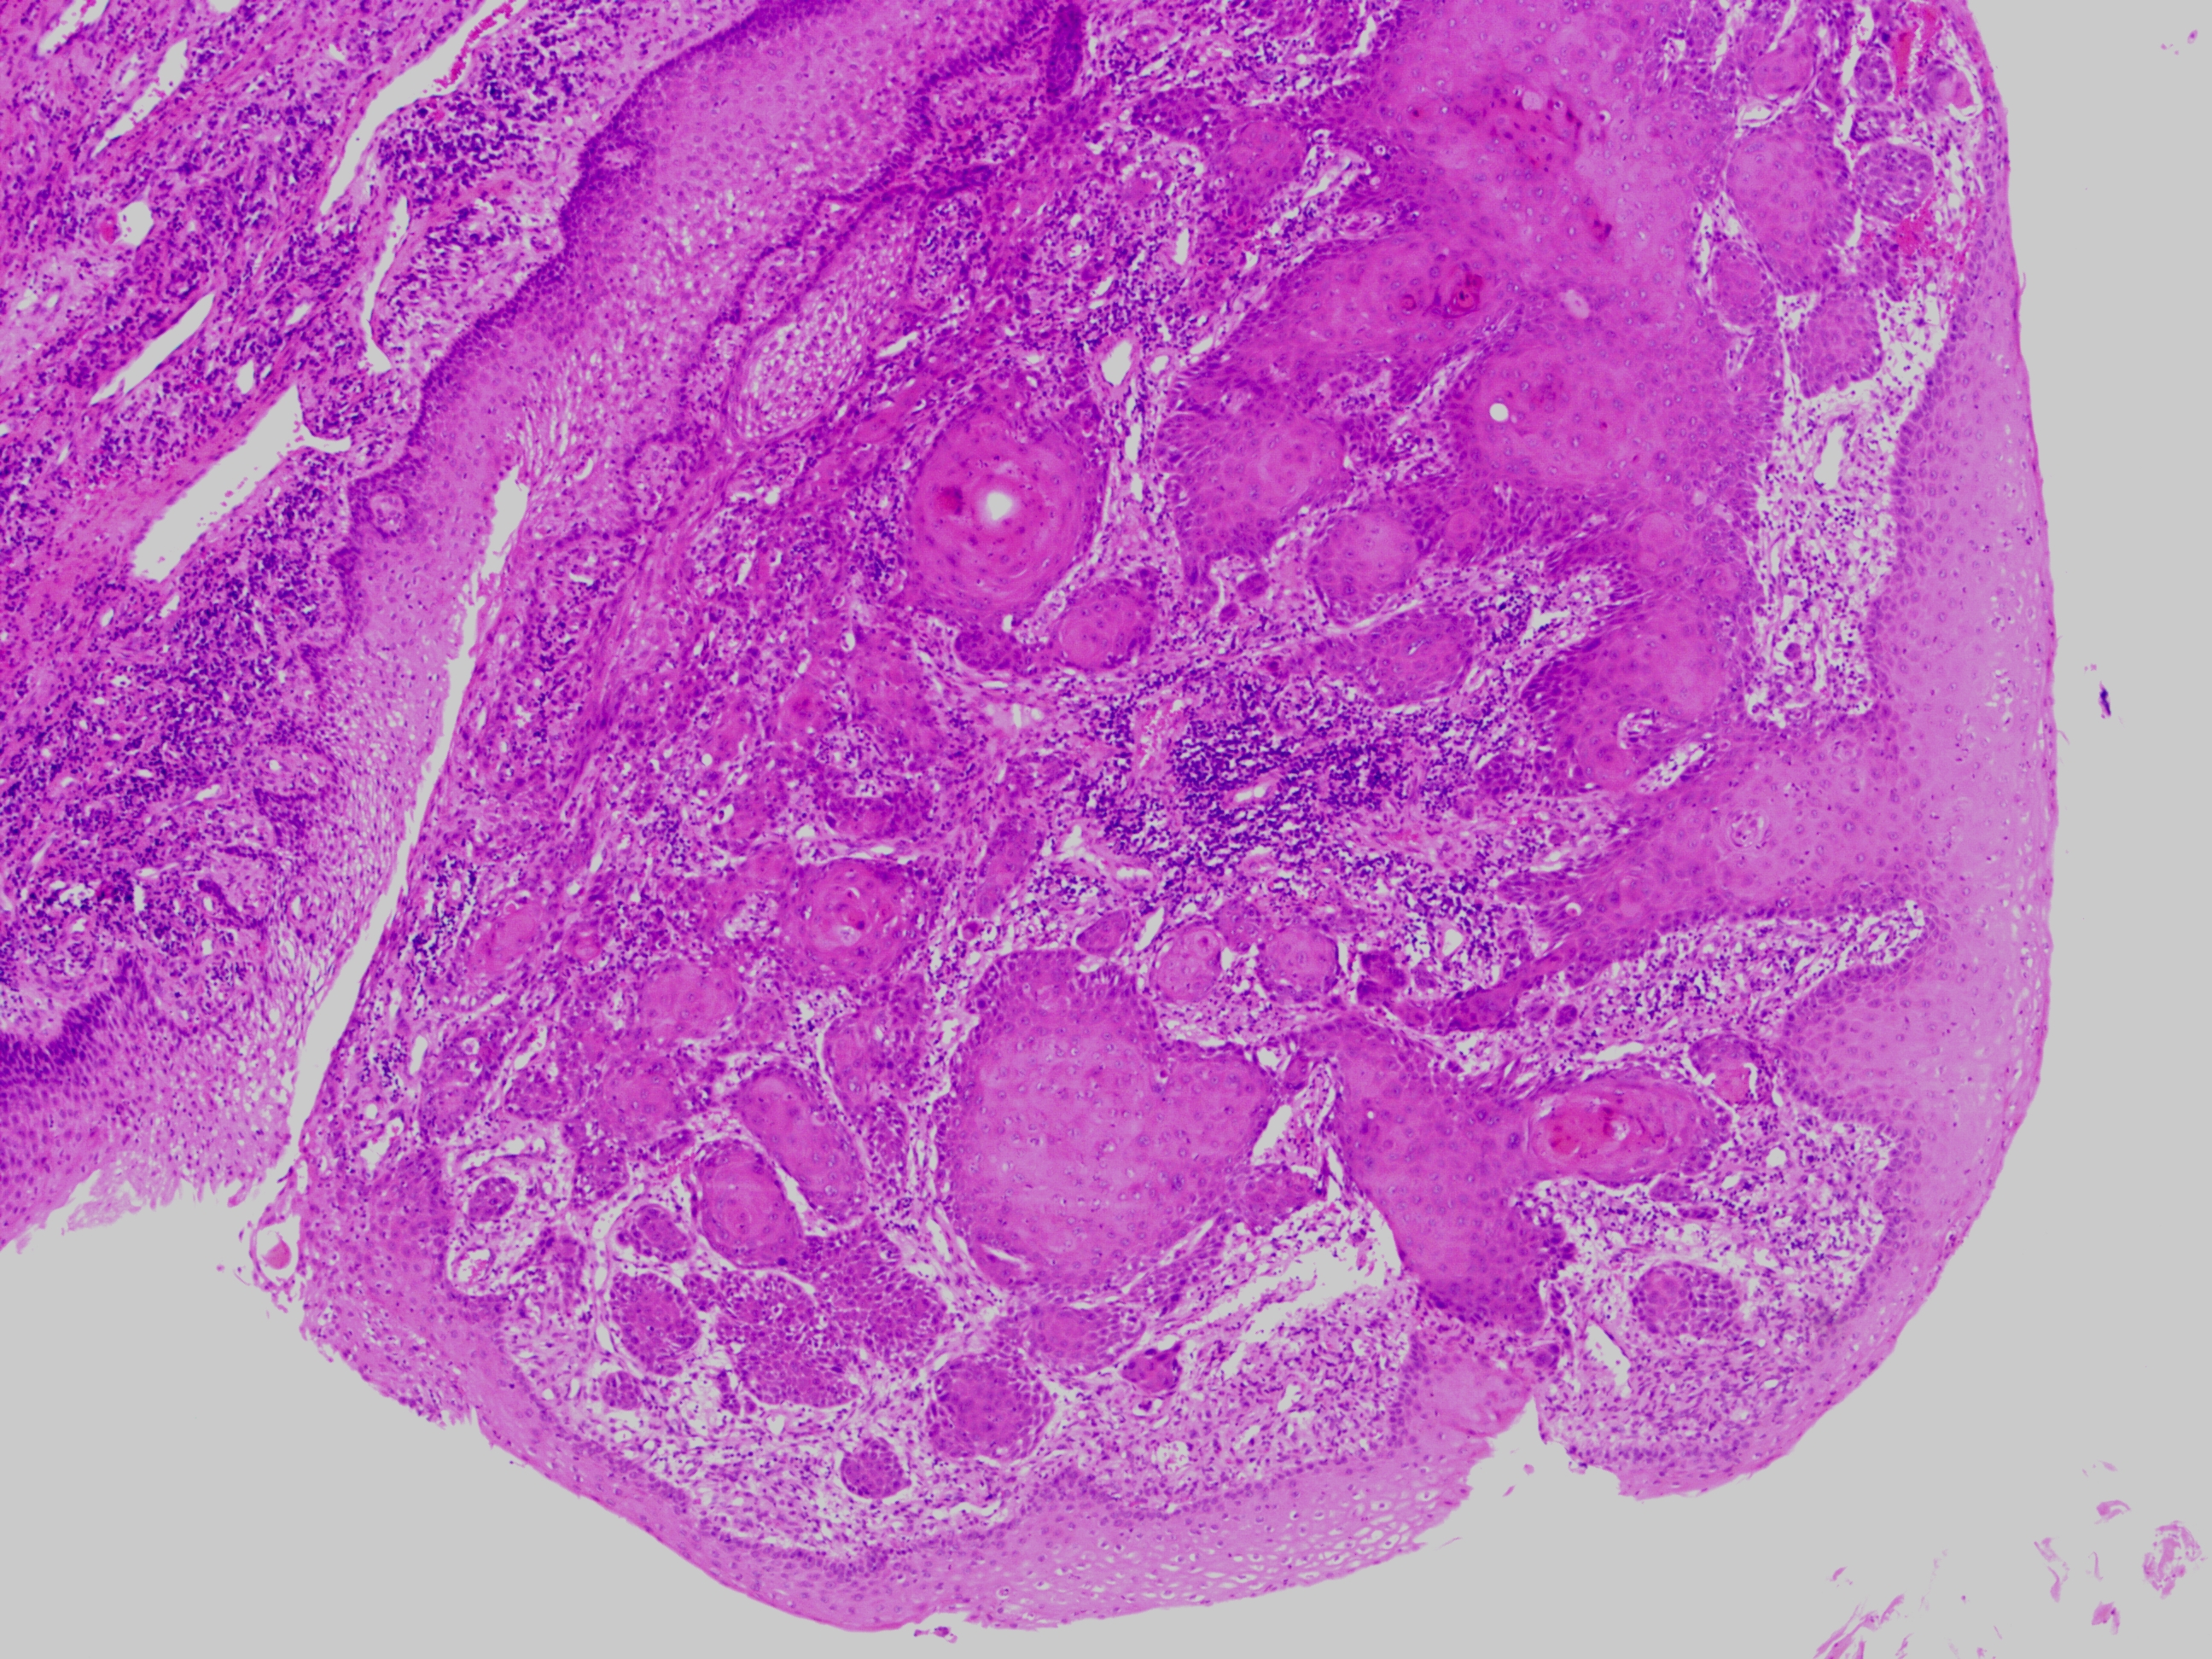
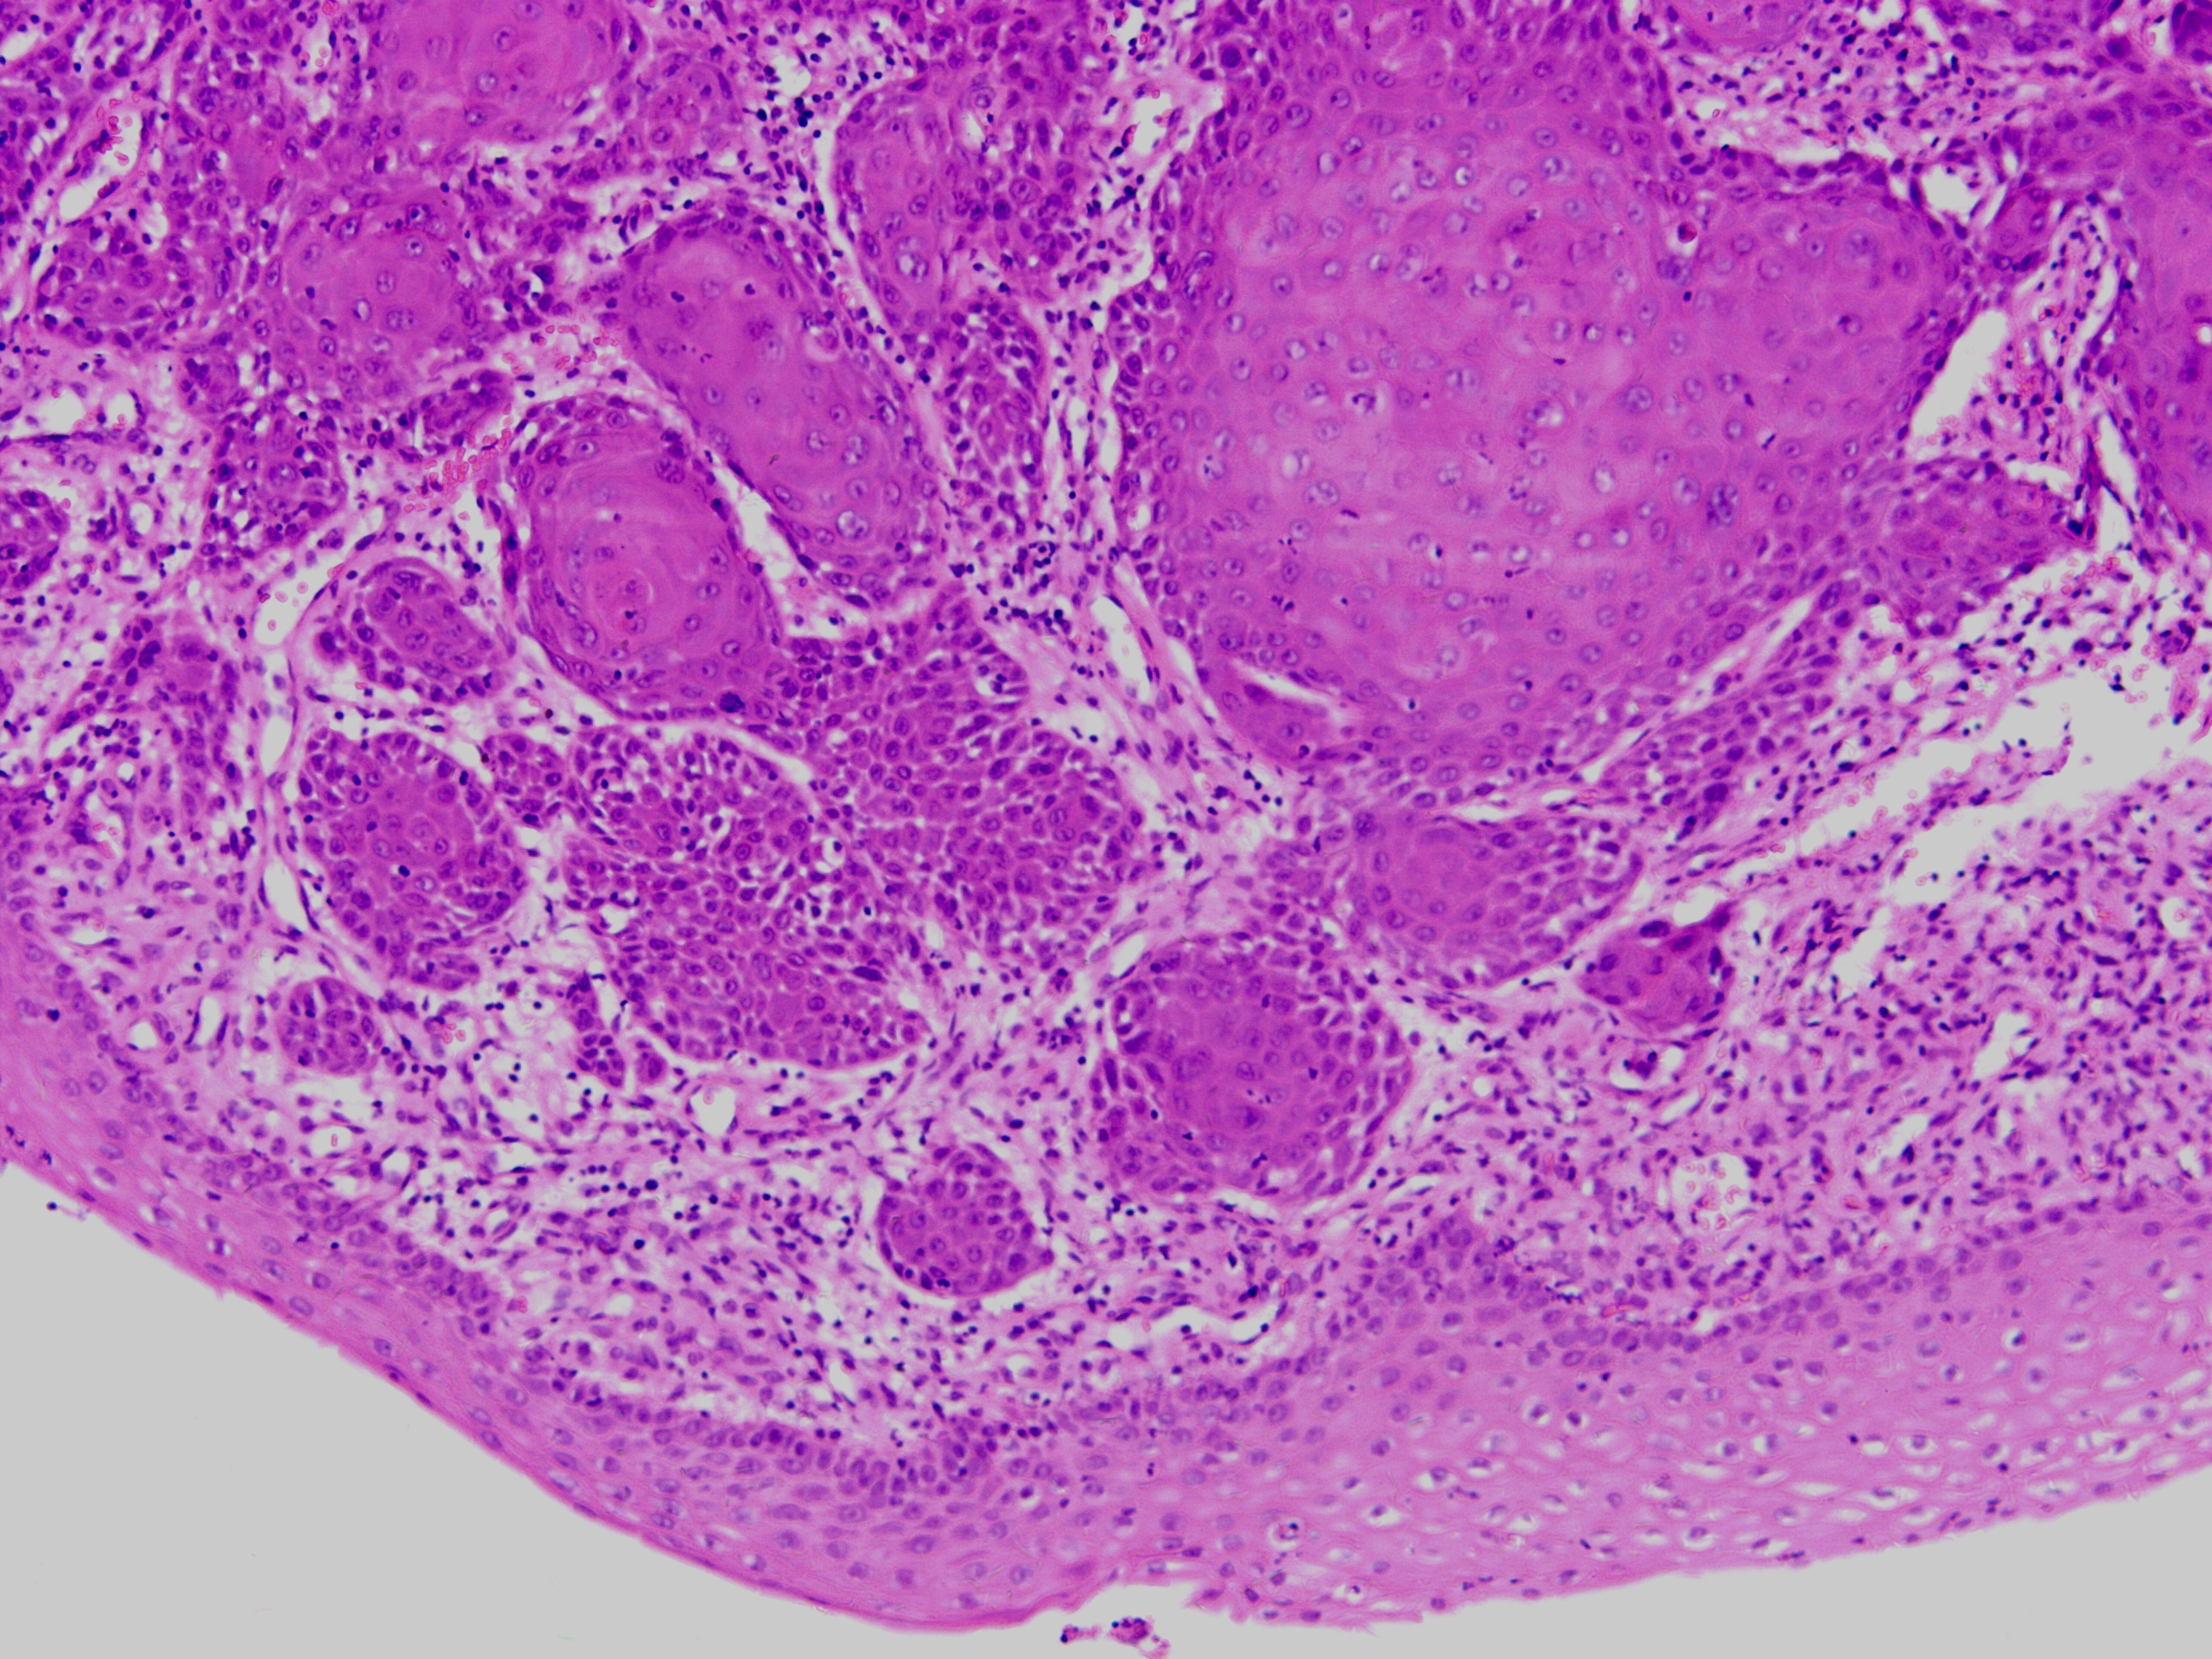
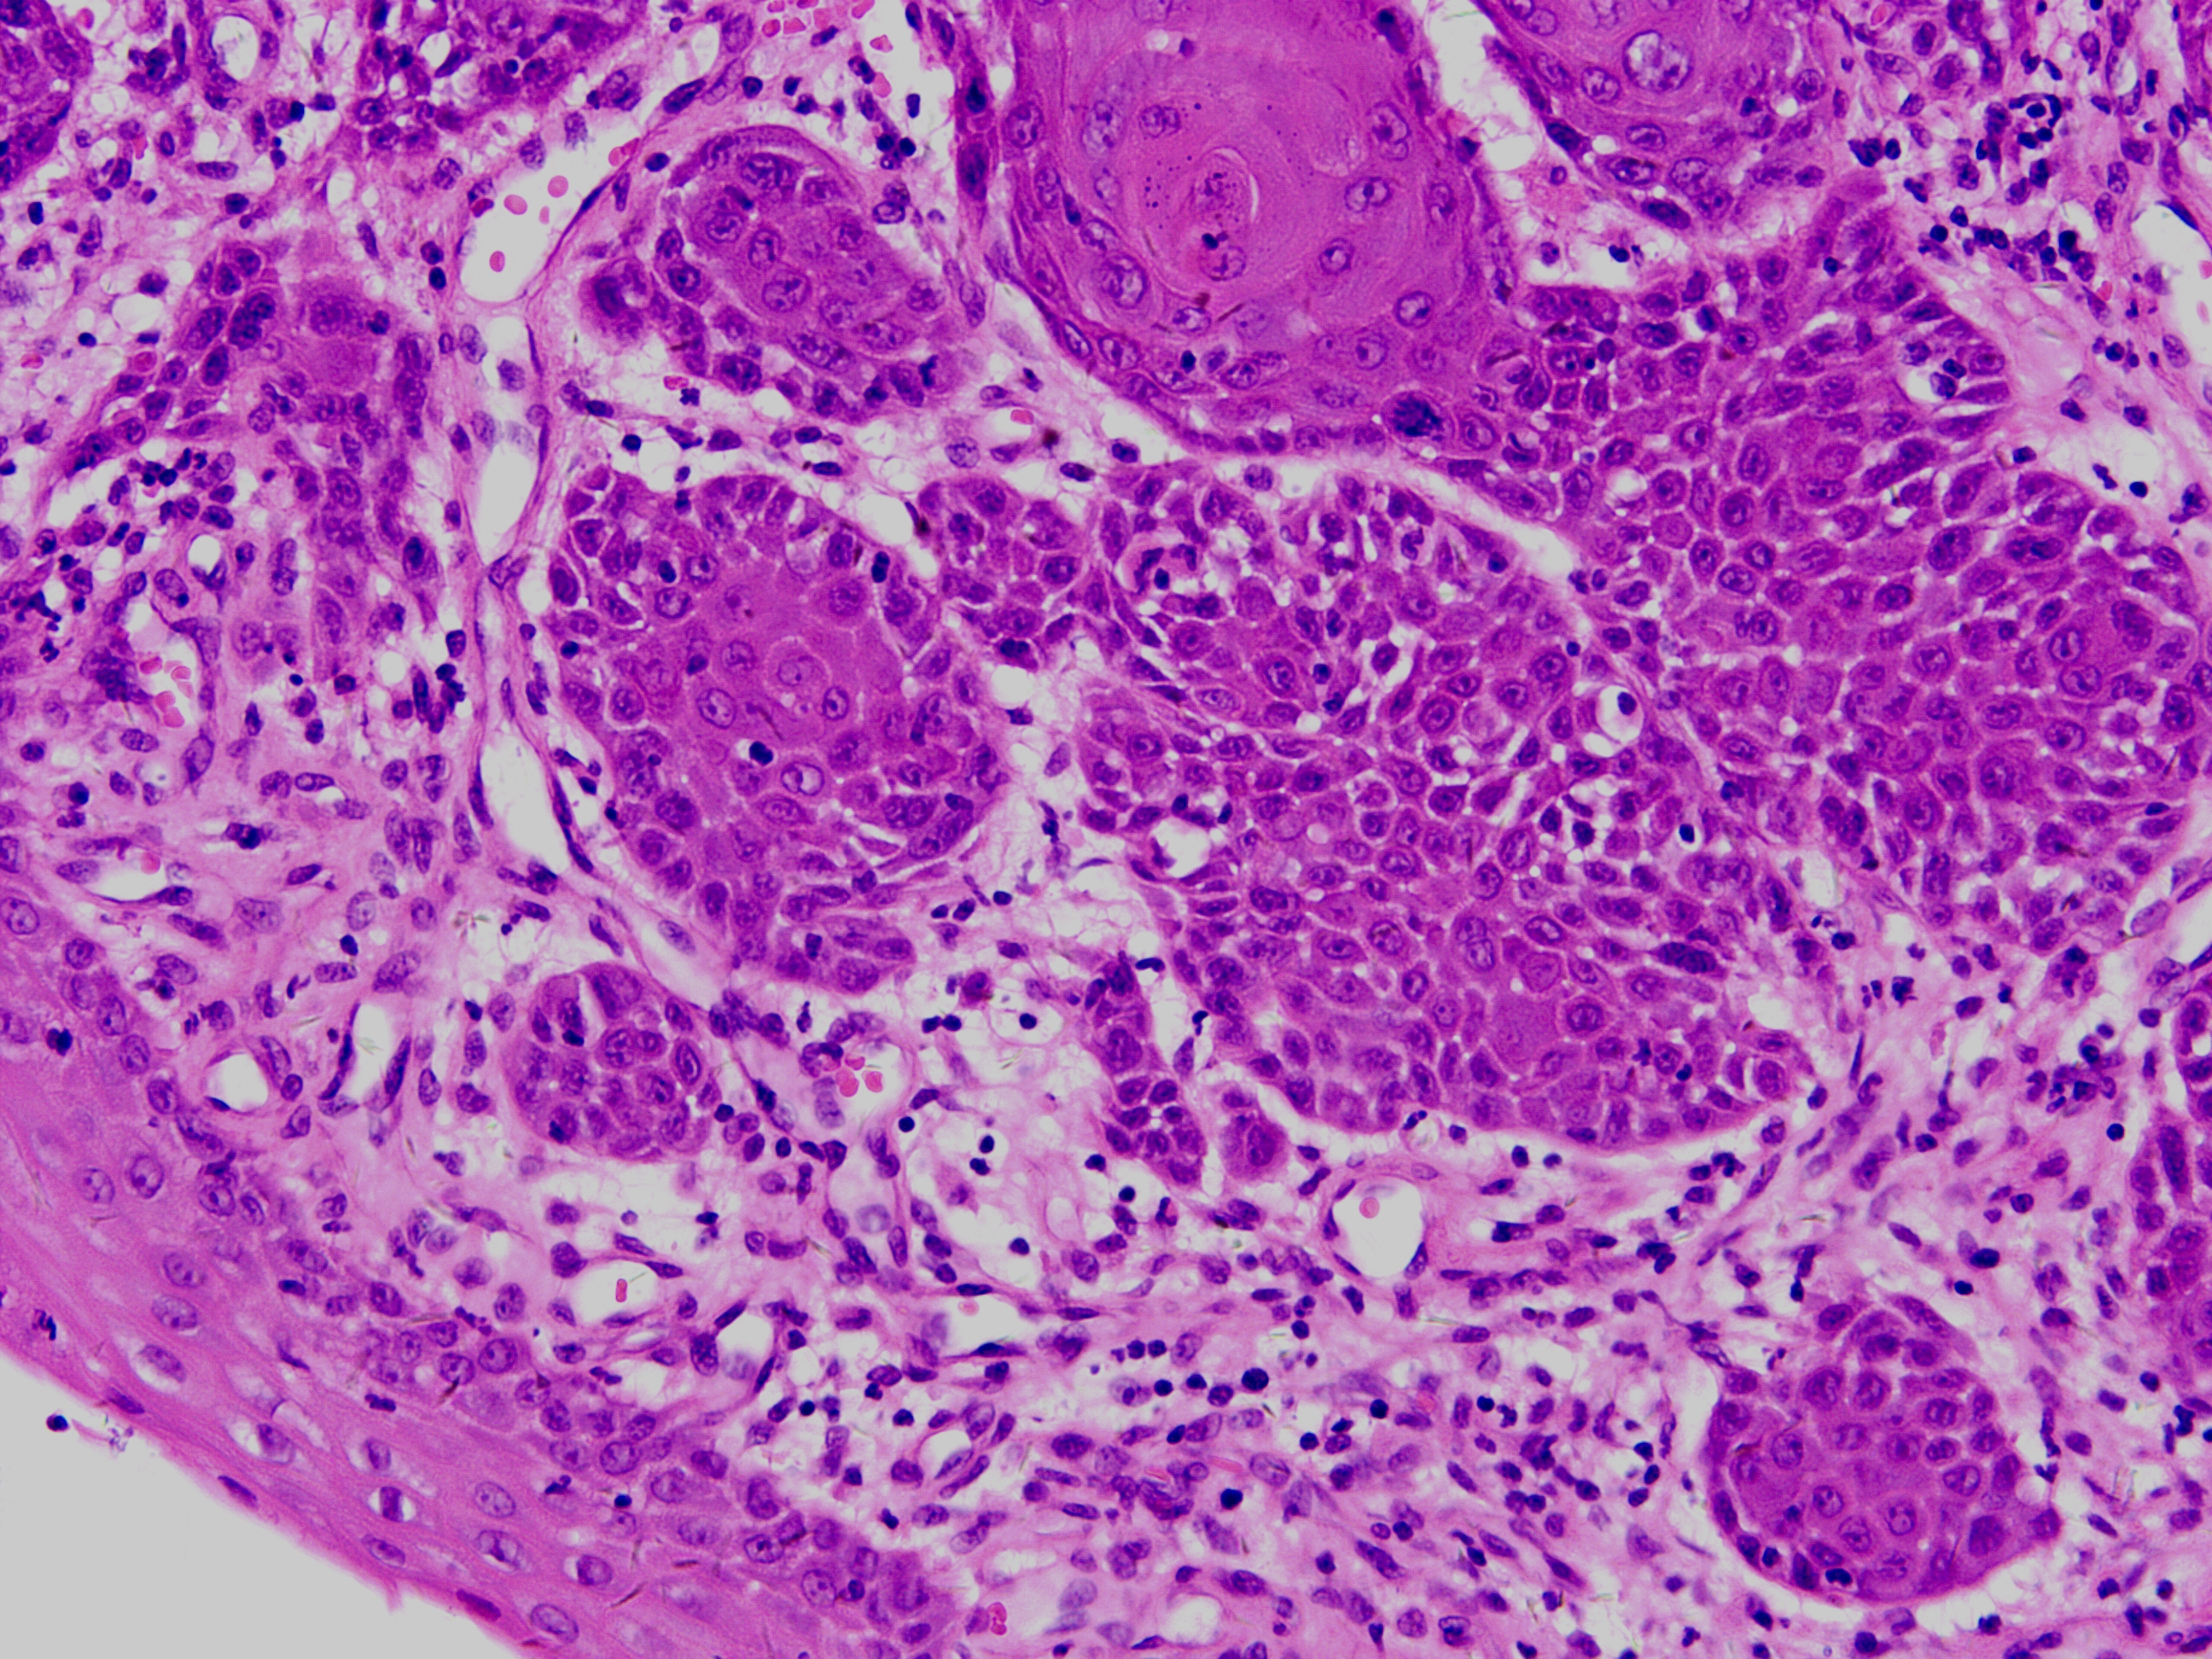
Histology of a lesion of the gingiva or jaw (H&E). The pathologist photographed the lesion using 4x, 10x and 20x objectives, in that order.
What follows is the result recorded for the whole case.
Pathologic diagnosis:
Squamous cell carcinoma, well differentiated.